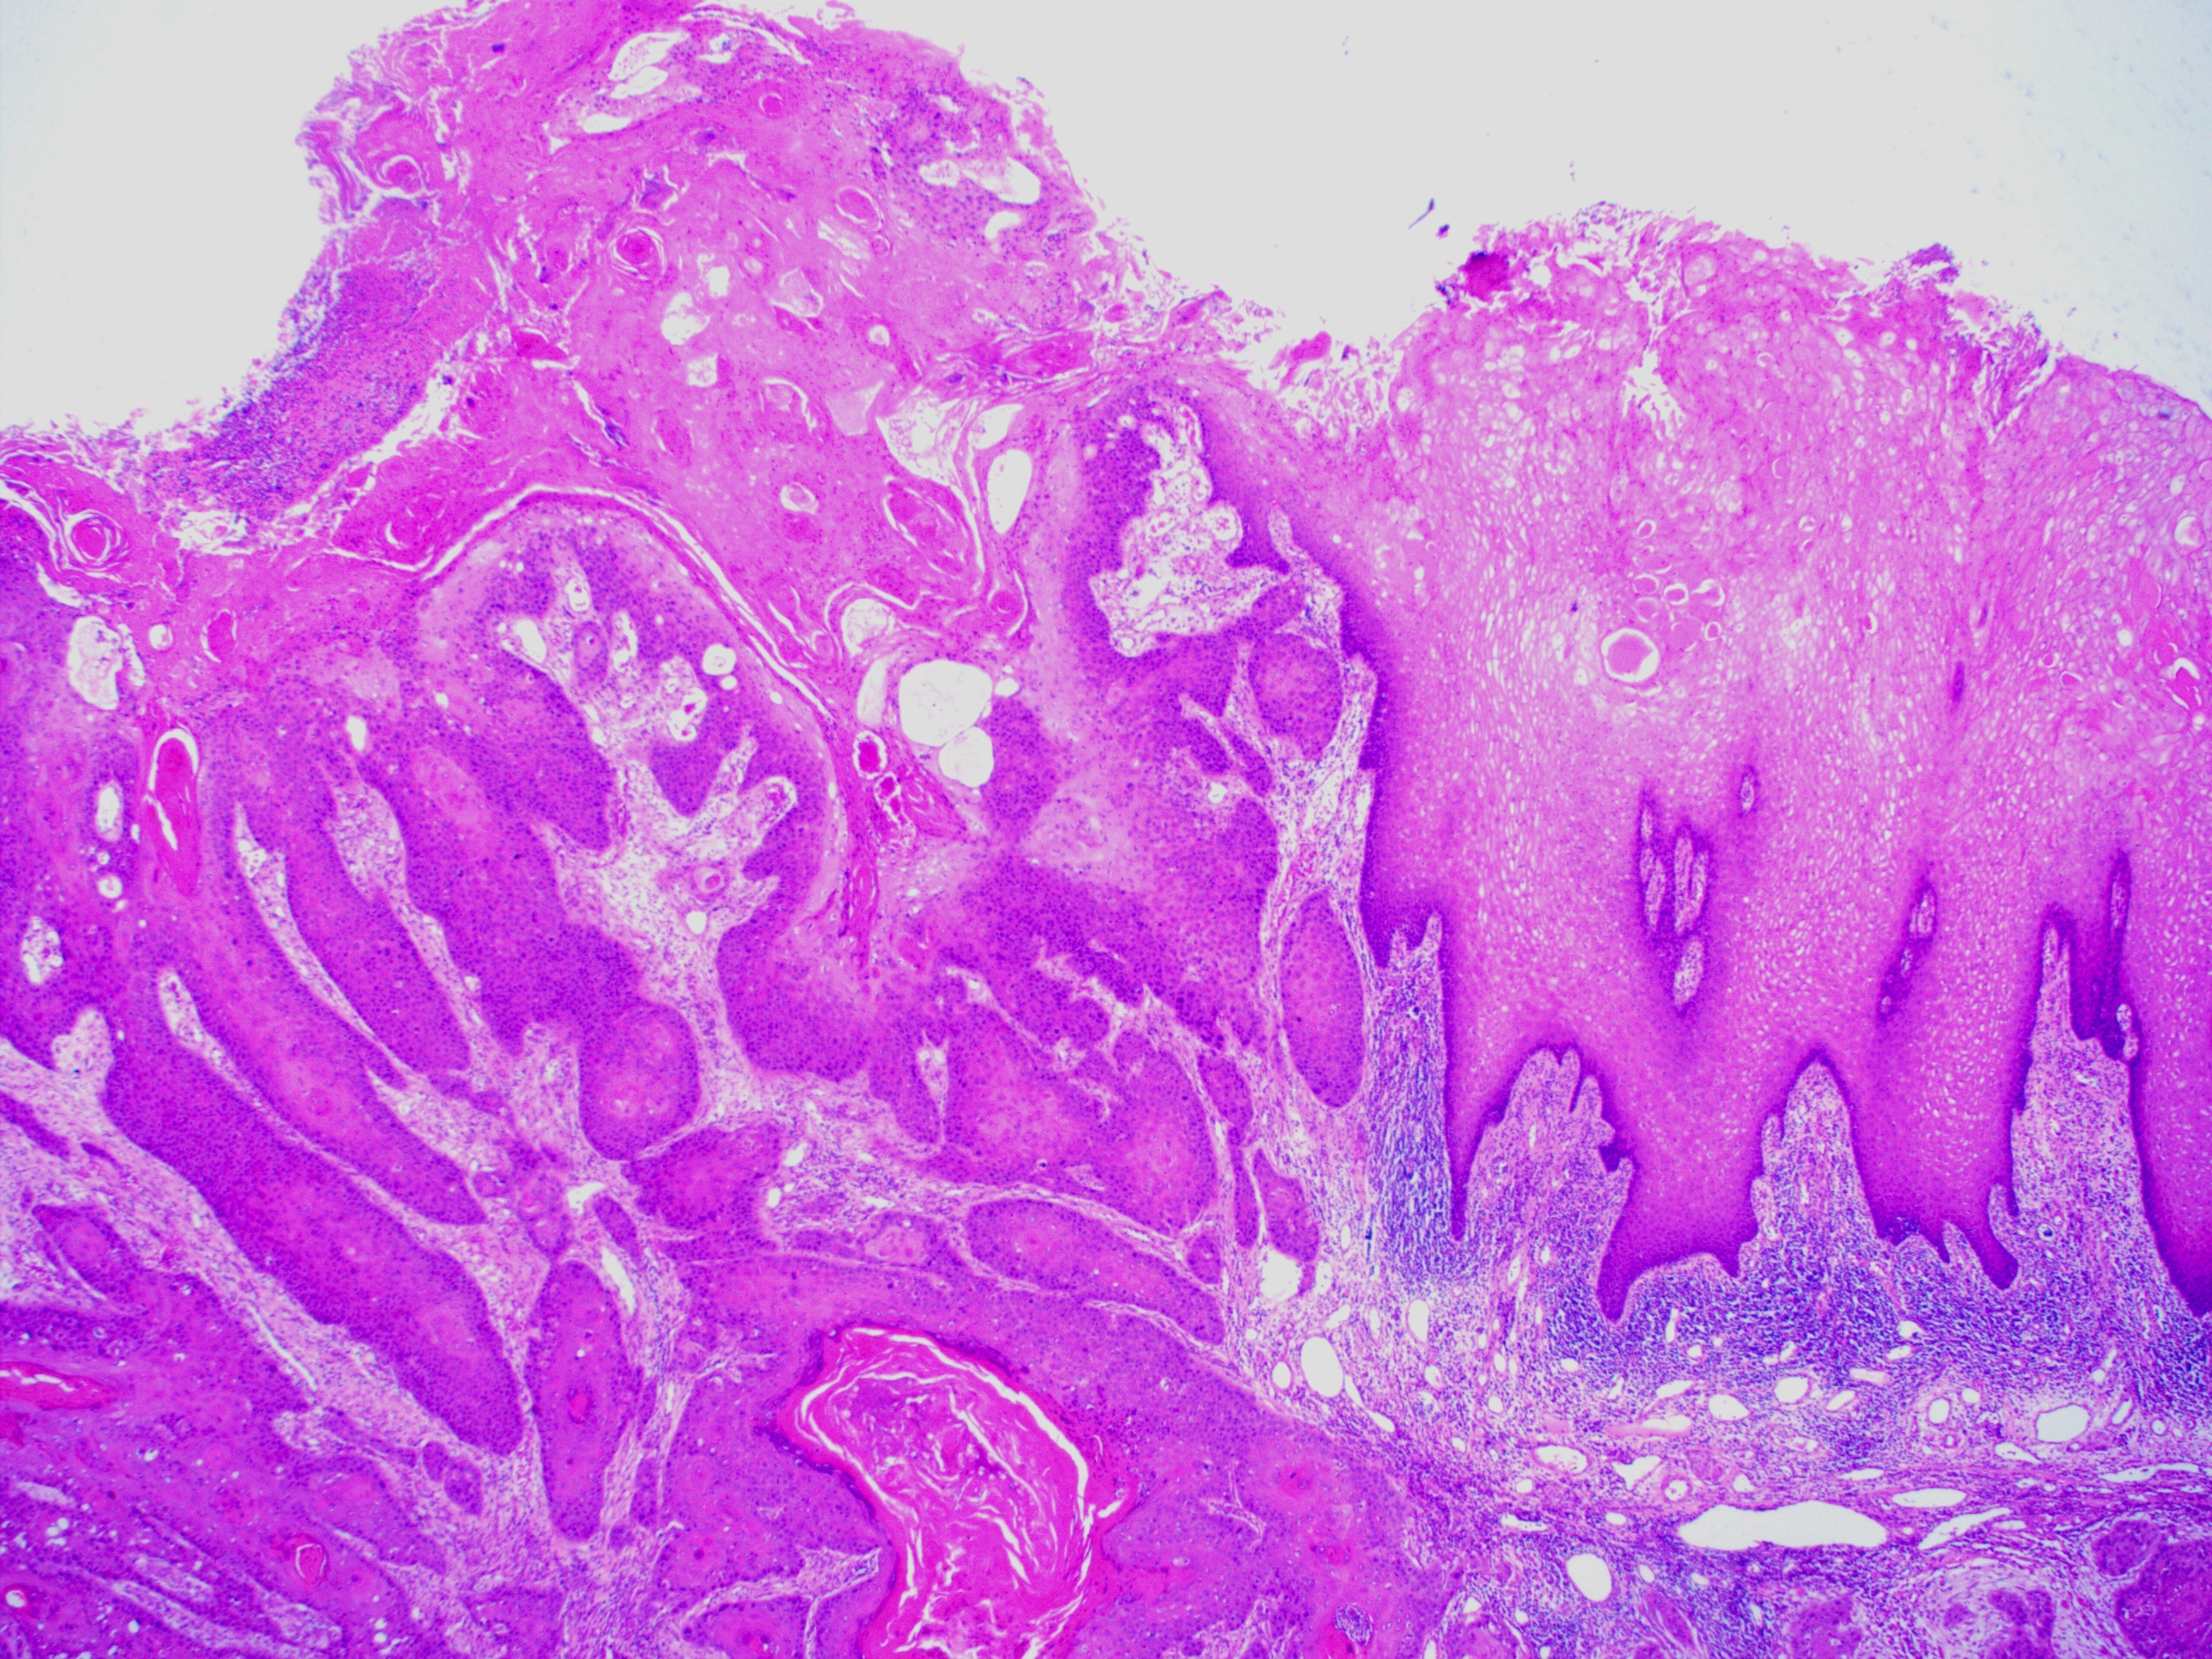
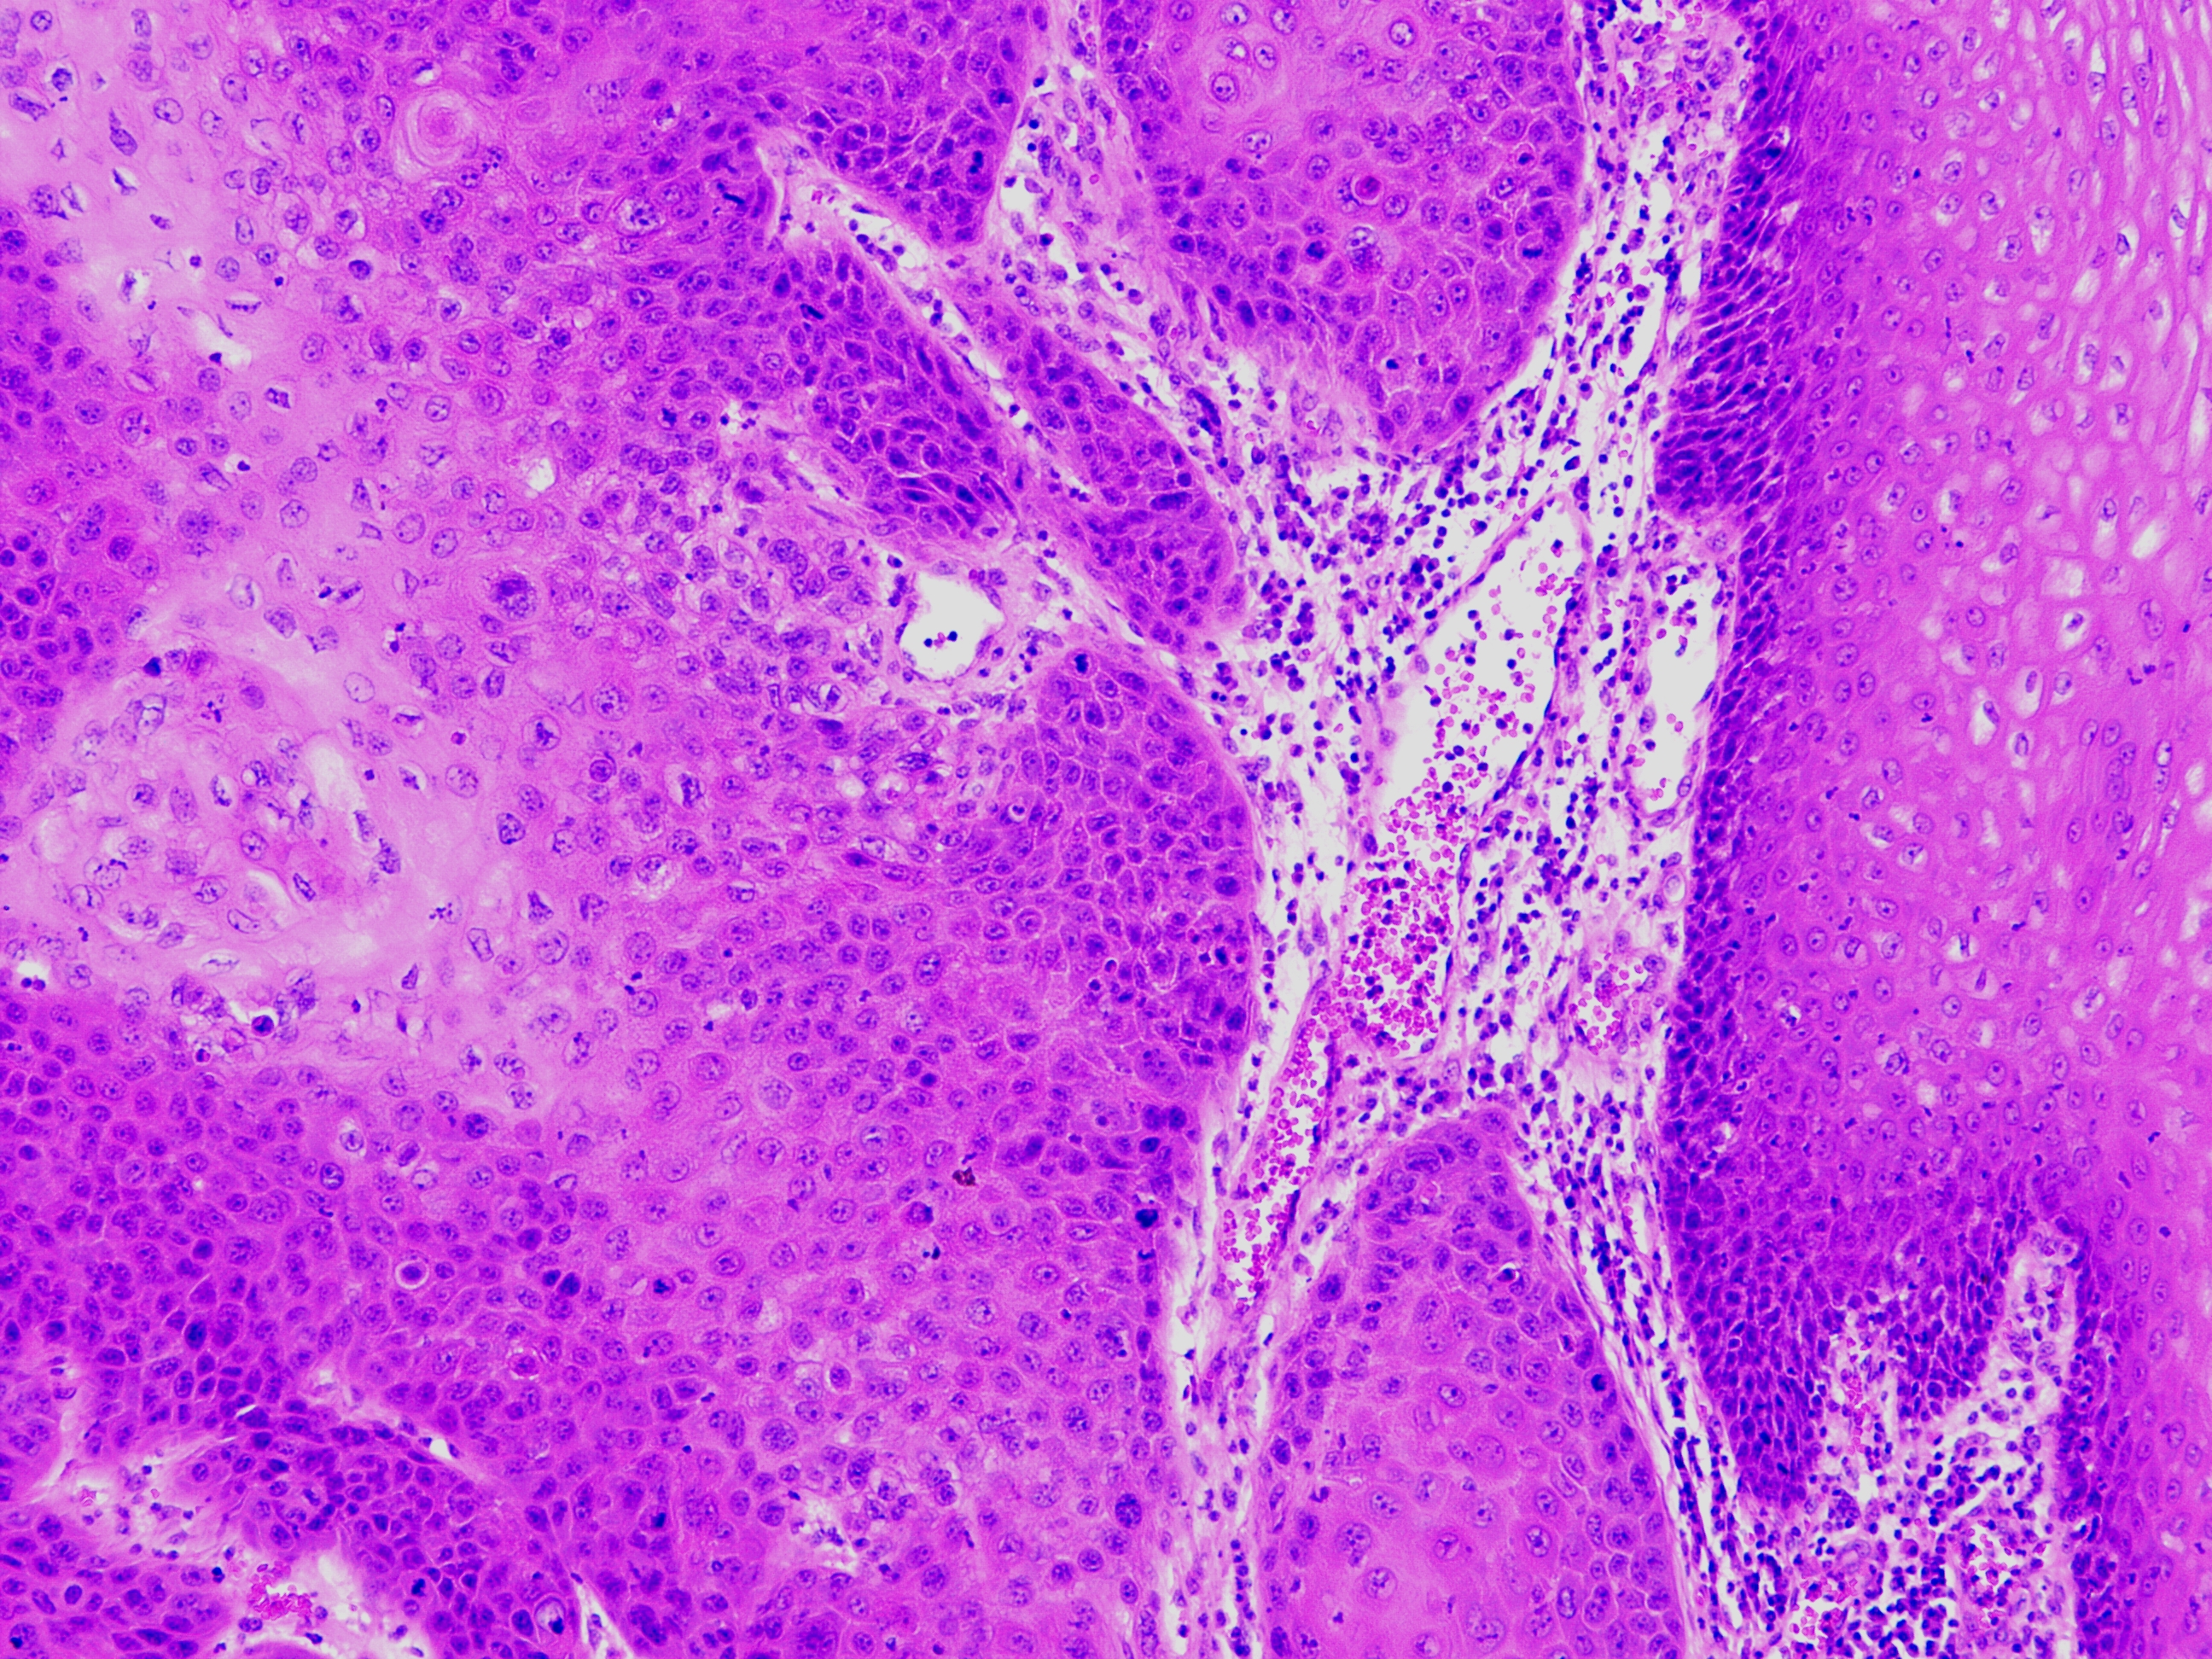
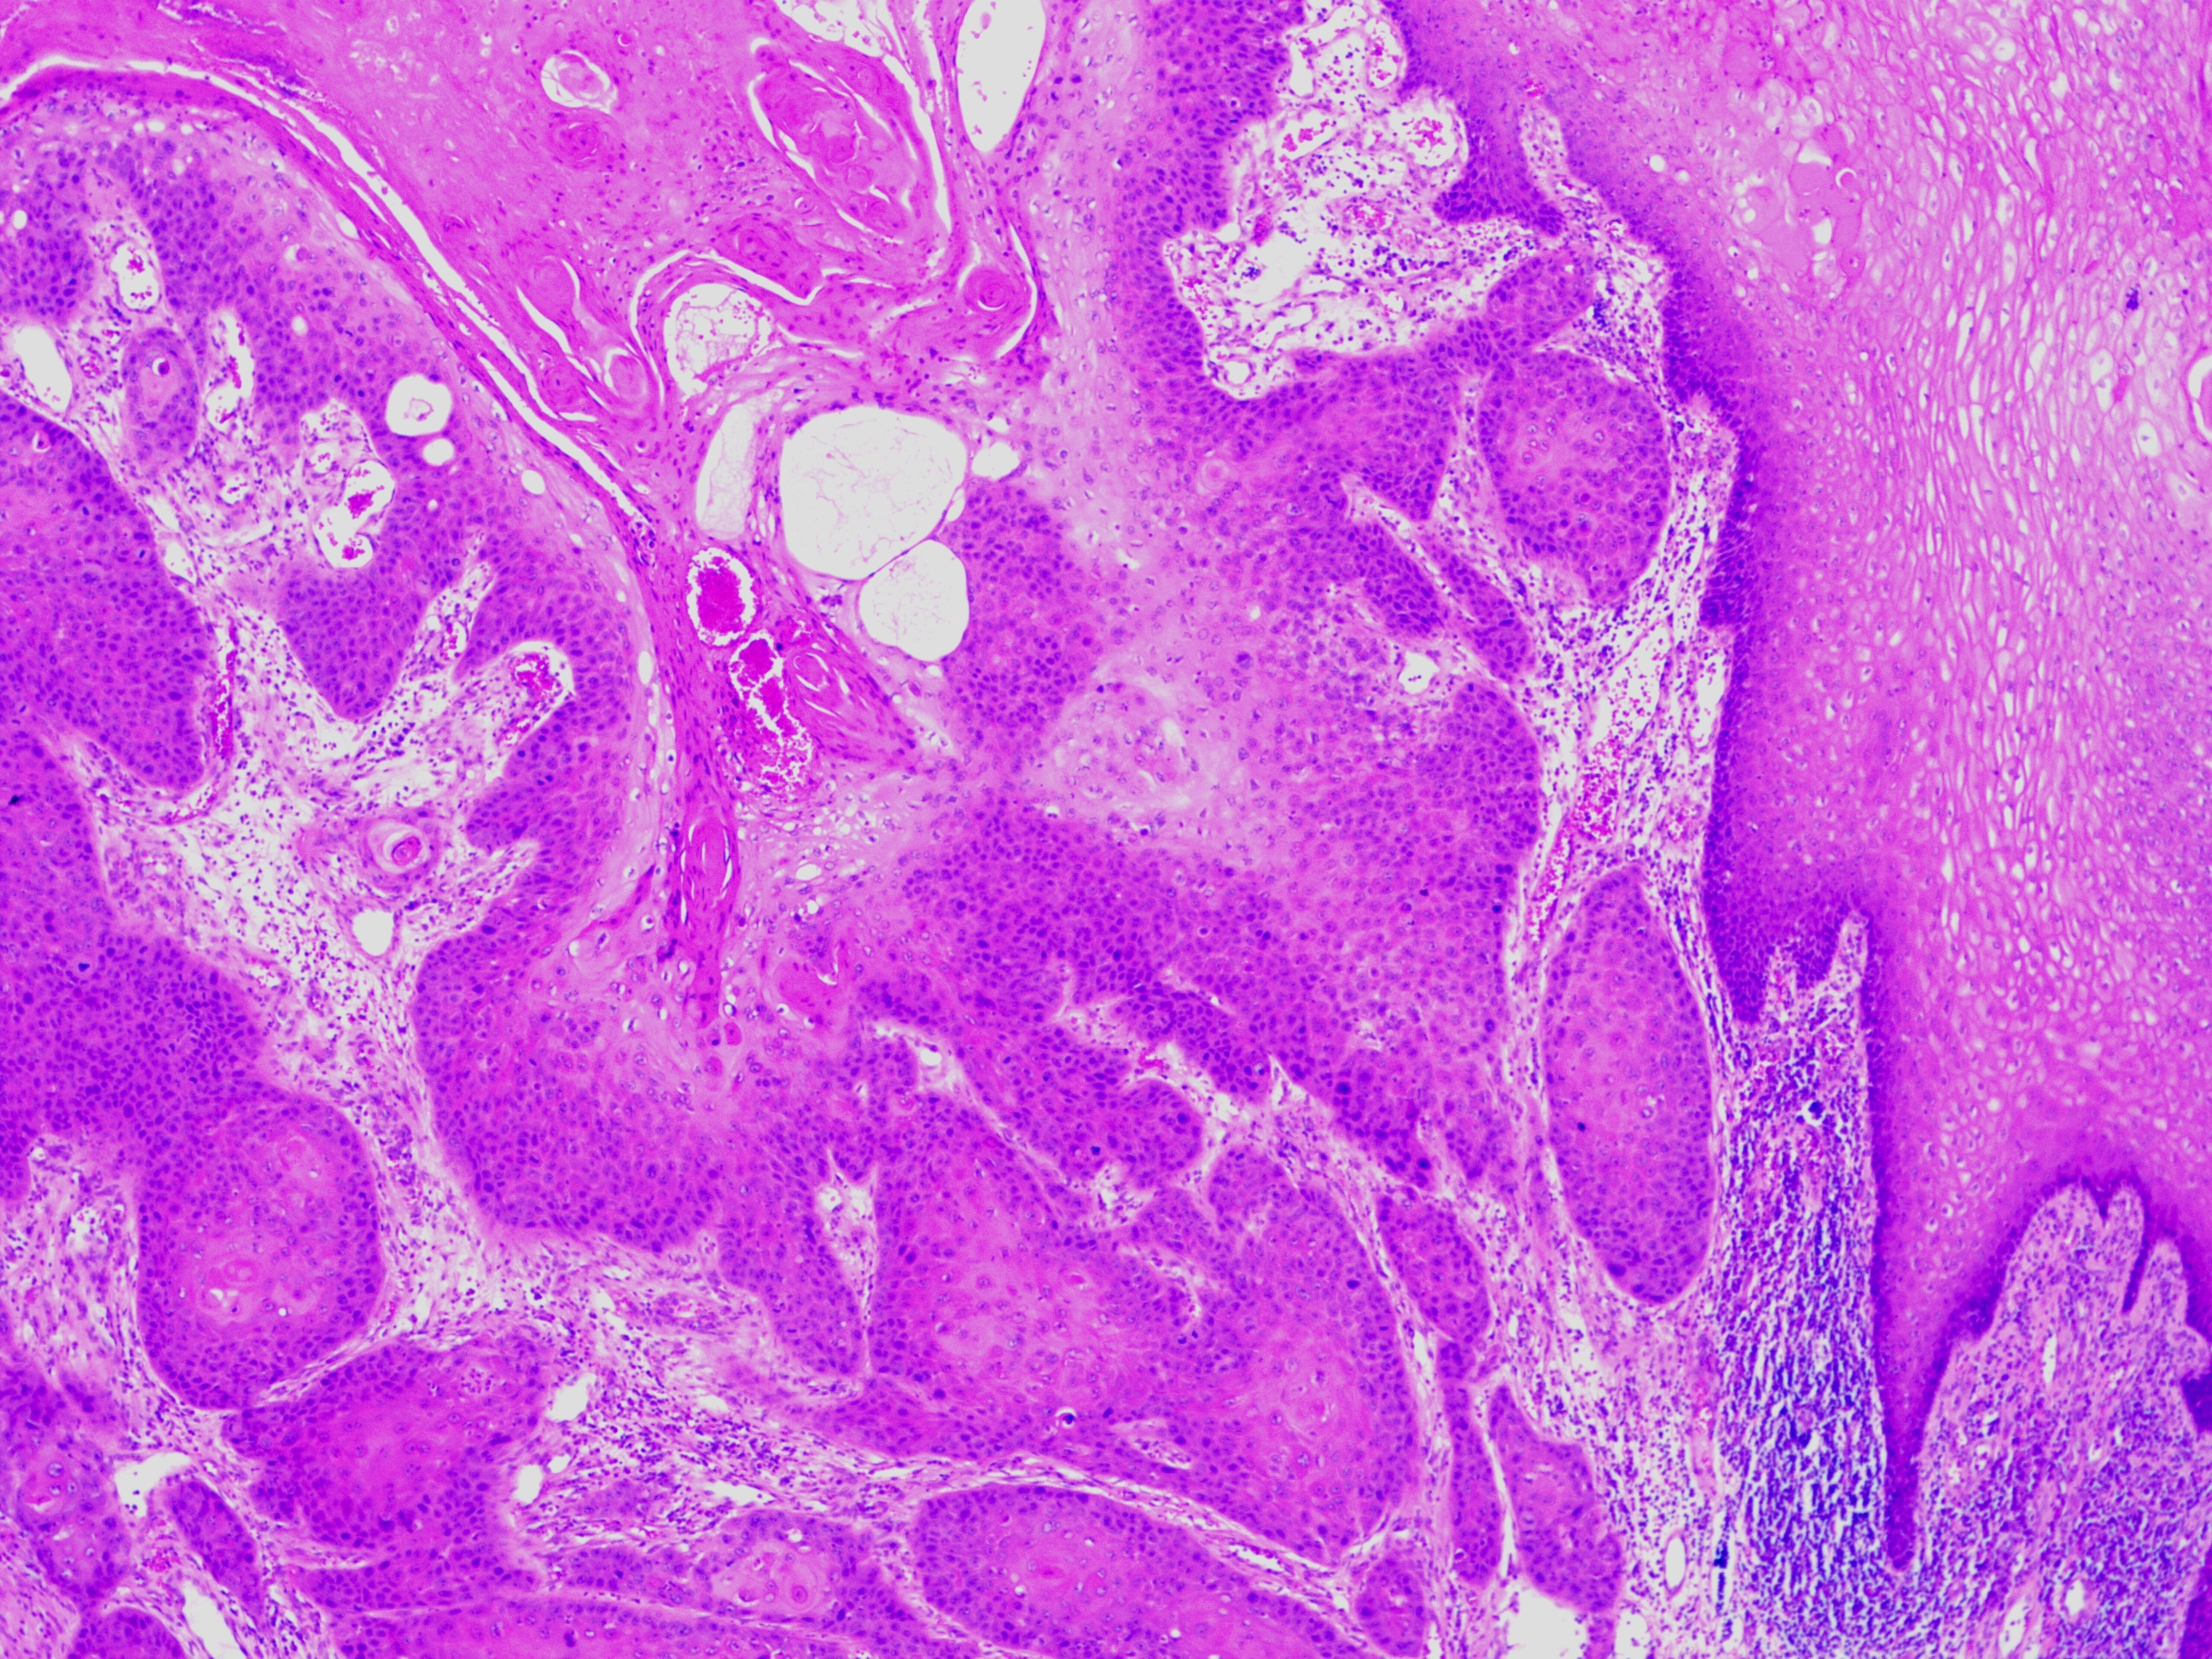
Light microscopy, hematoxylin and eosin stain, tissue from the tongue. In view is the lesion using 2x, 10x and 4x objectives, in that order.
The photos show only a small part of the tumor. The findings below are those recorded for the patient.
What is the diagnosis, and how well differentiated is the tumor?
Squamous cell carcinoma, well differentiated.
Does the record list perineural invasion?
No, none was recorded.
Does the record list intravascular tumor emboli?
No.
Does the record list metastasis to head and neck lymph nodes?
No.
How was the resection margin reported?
Negative.